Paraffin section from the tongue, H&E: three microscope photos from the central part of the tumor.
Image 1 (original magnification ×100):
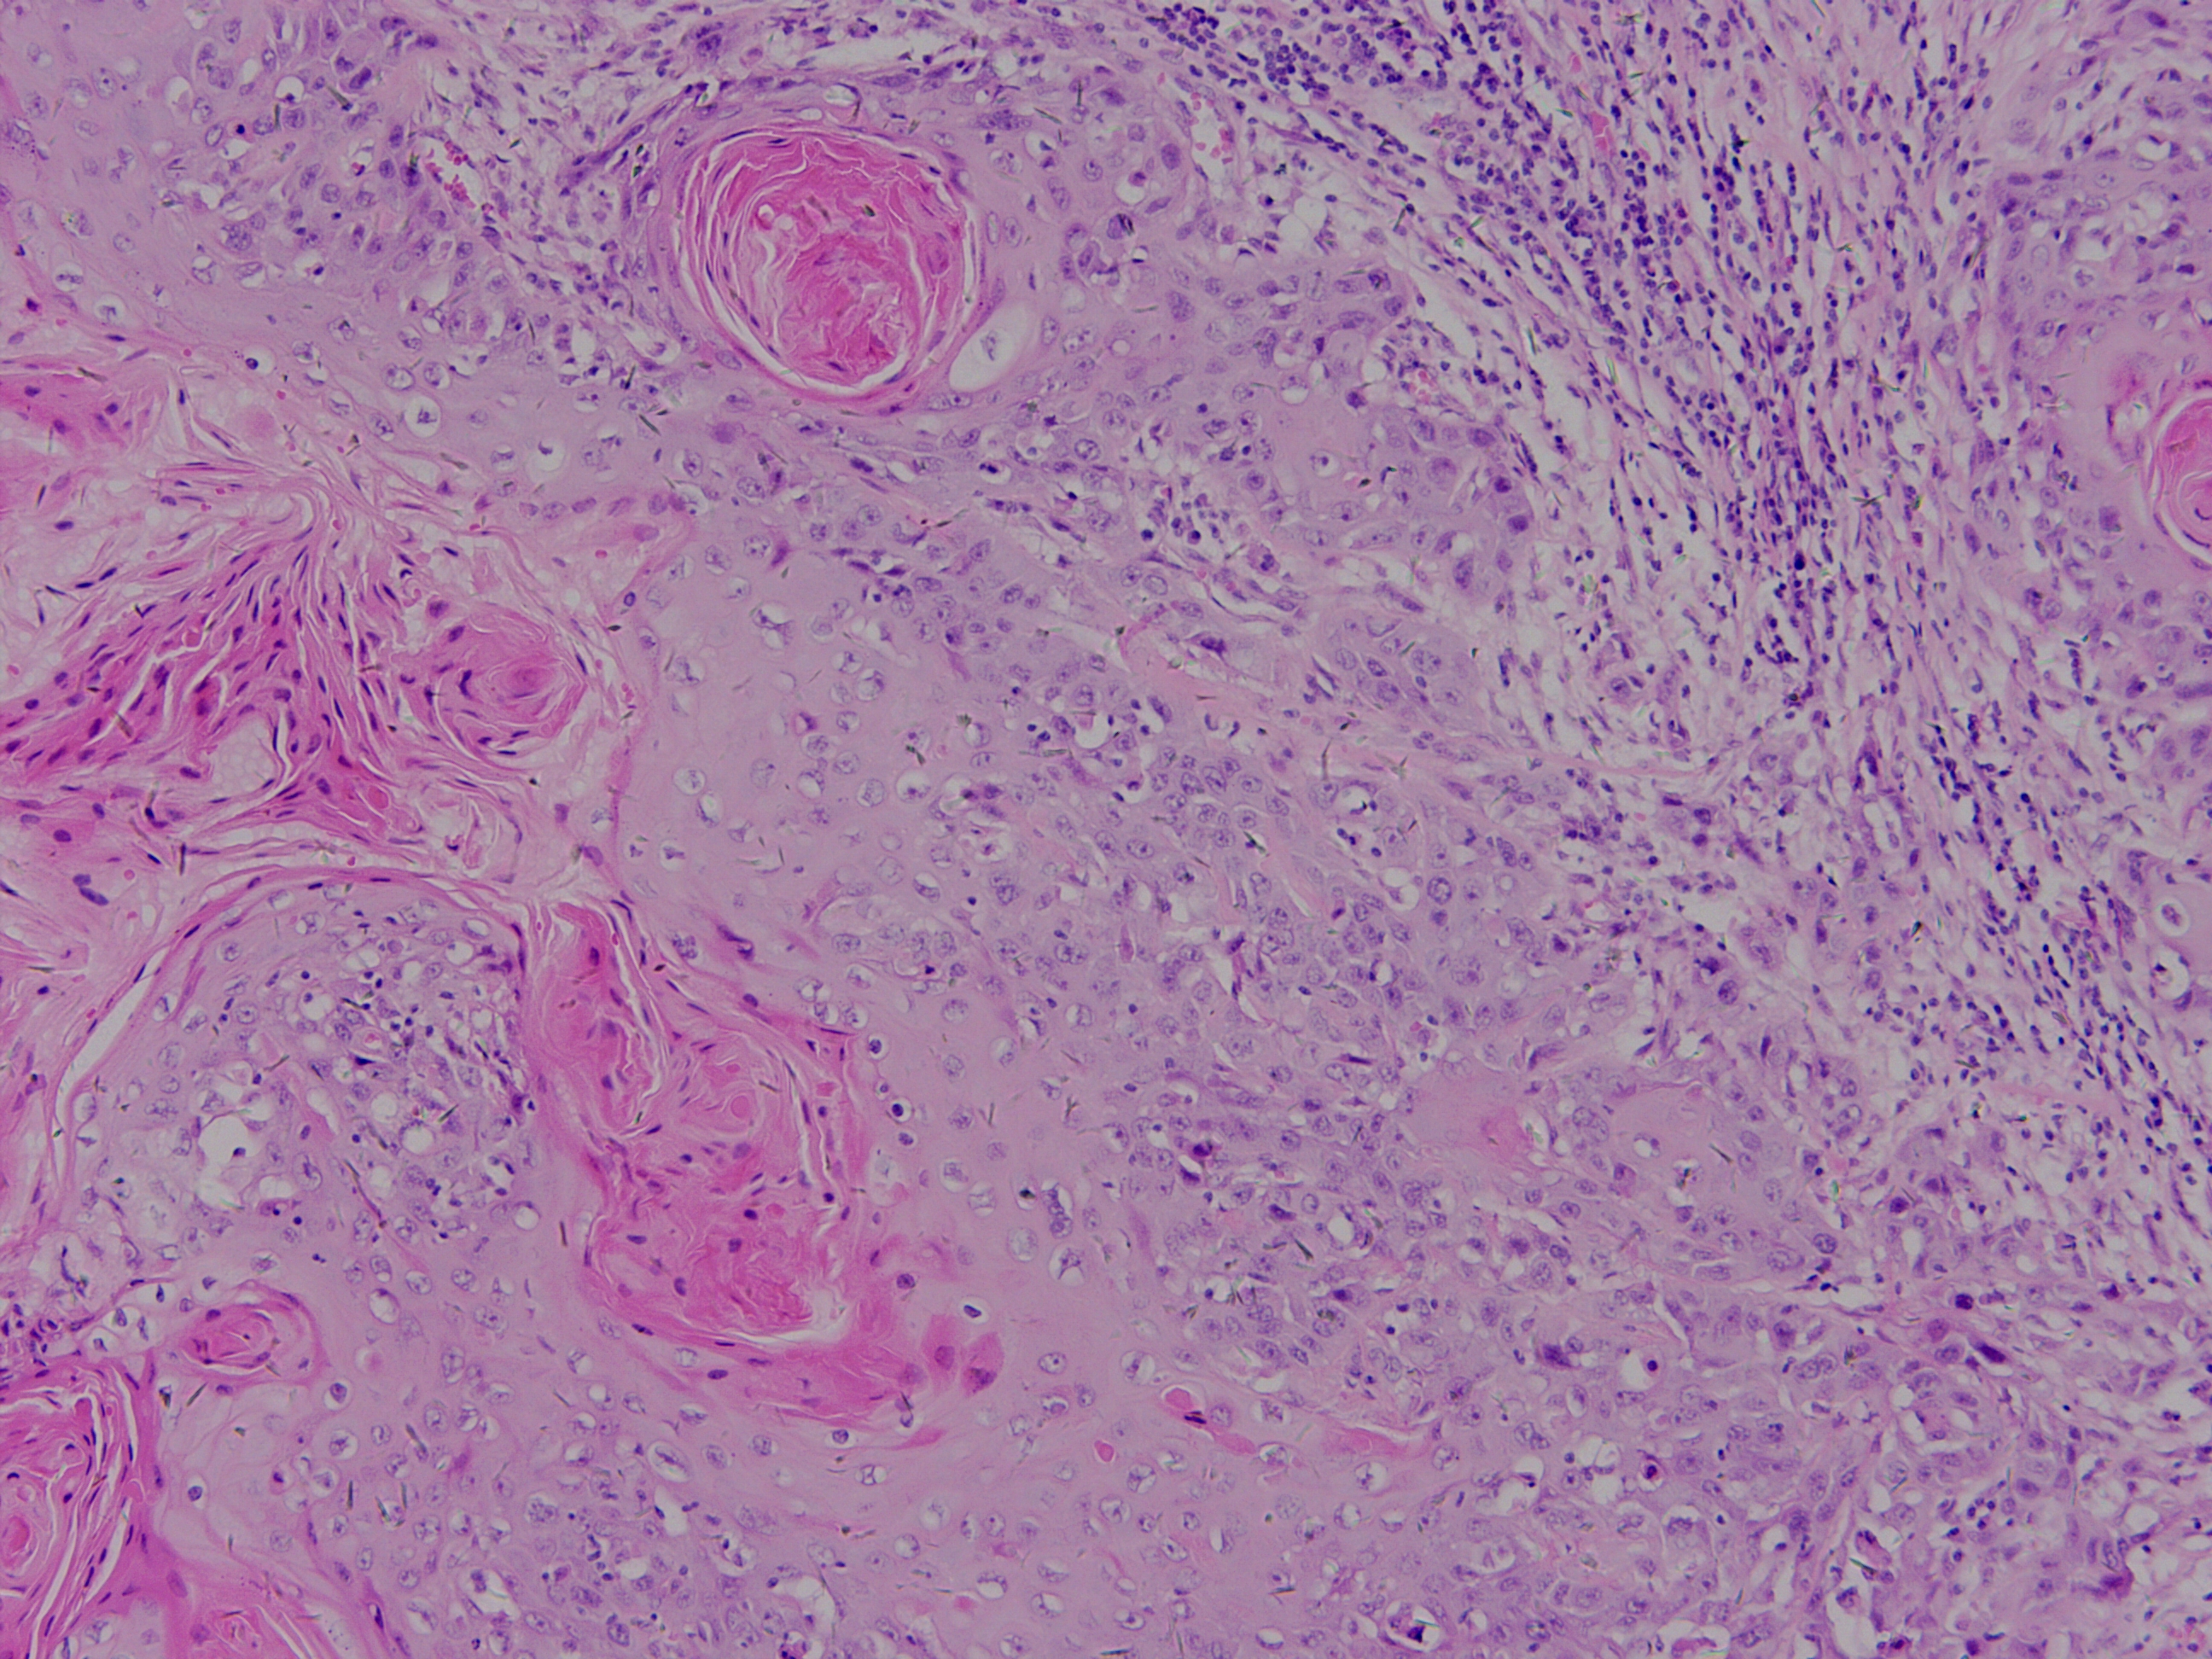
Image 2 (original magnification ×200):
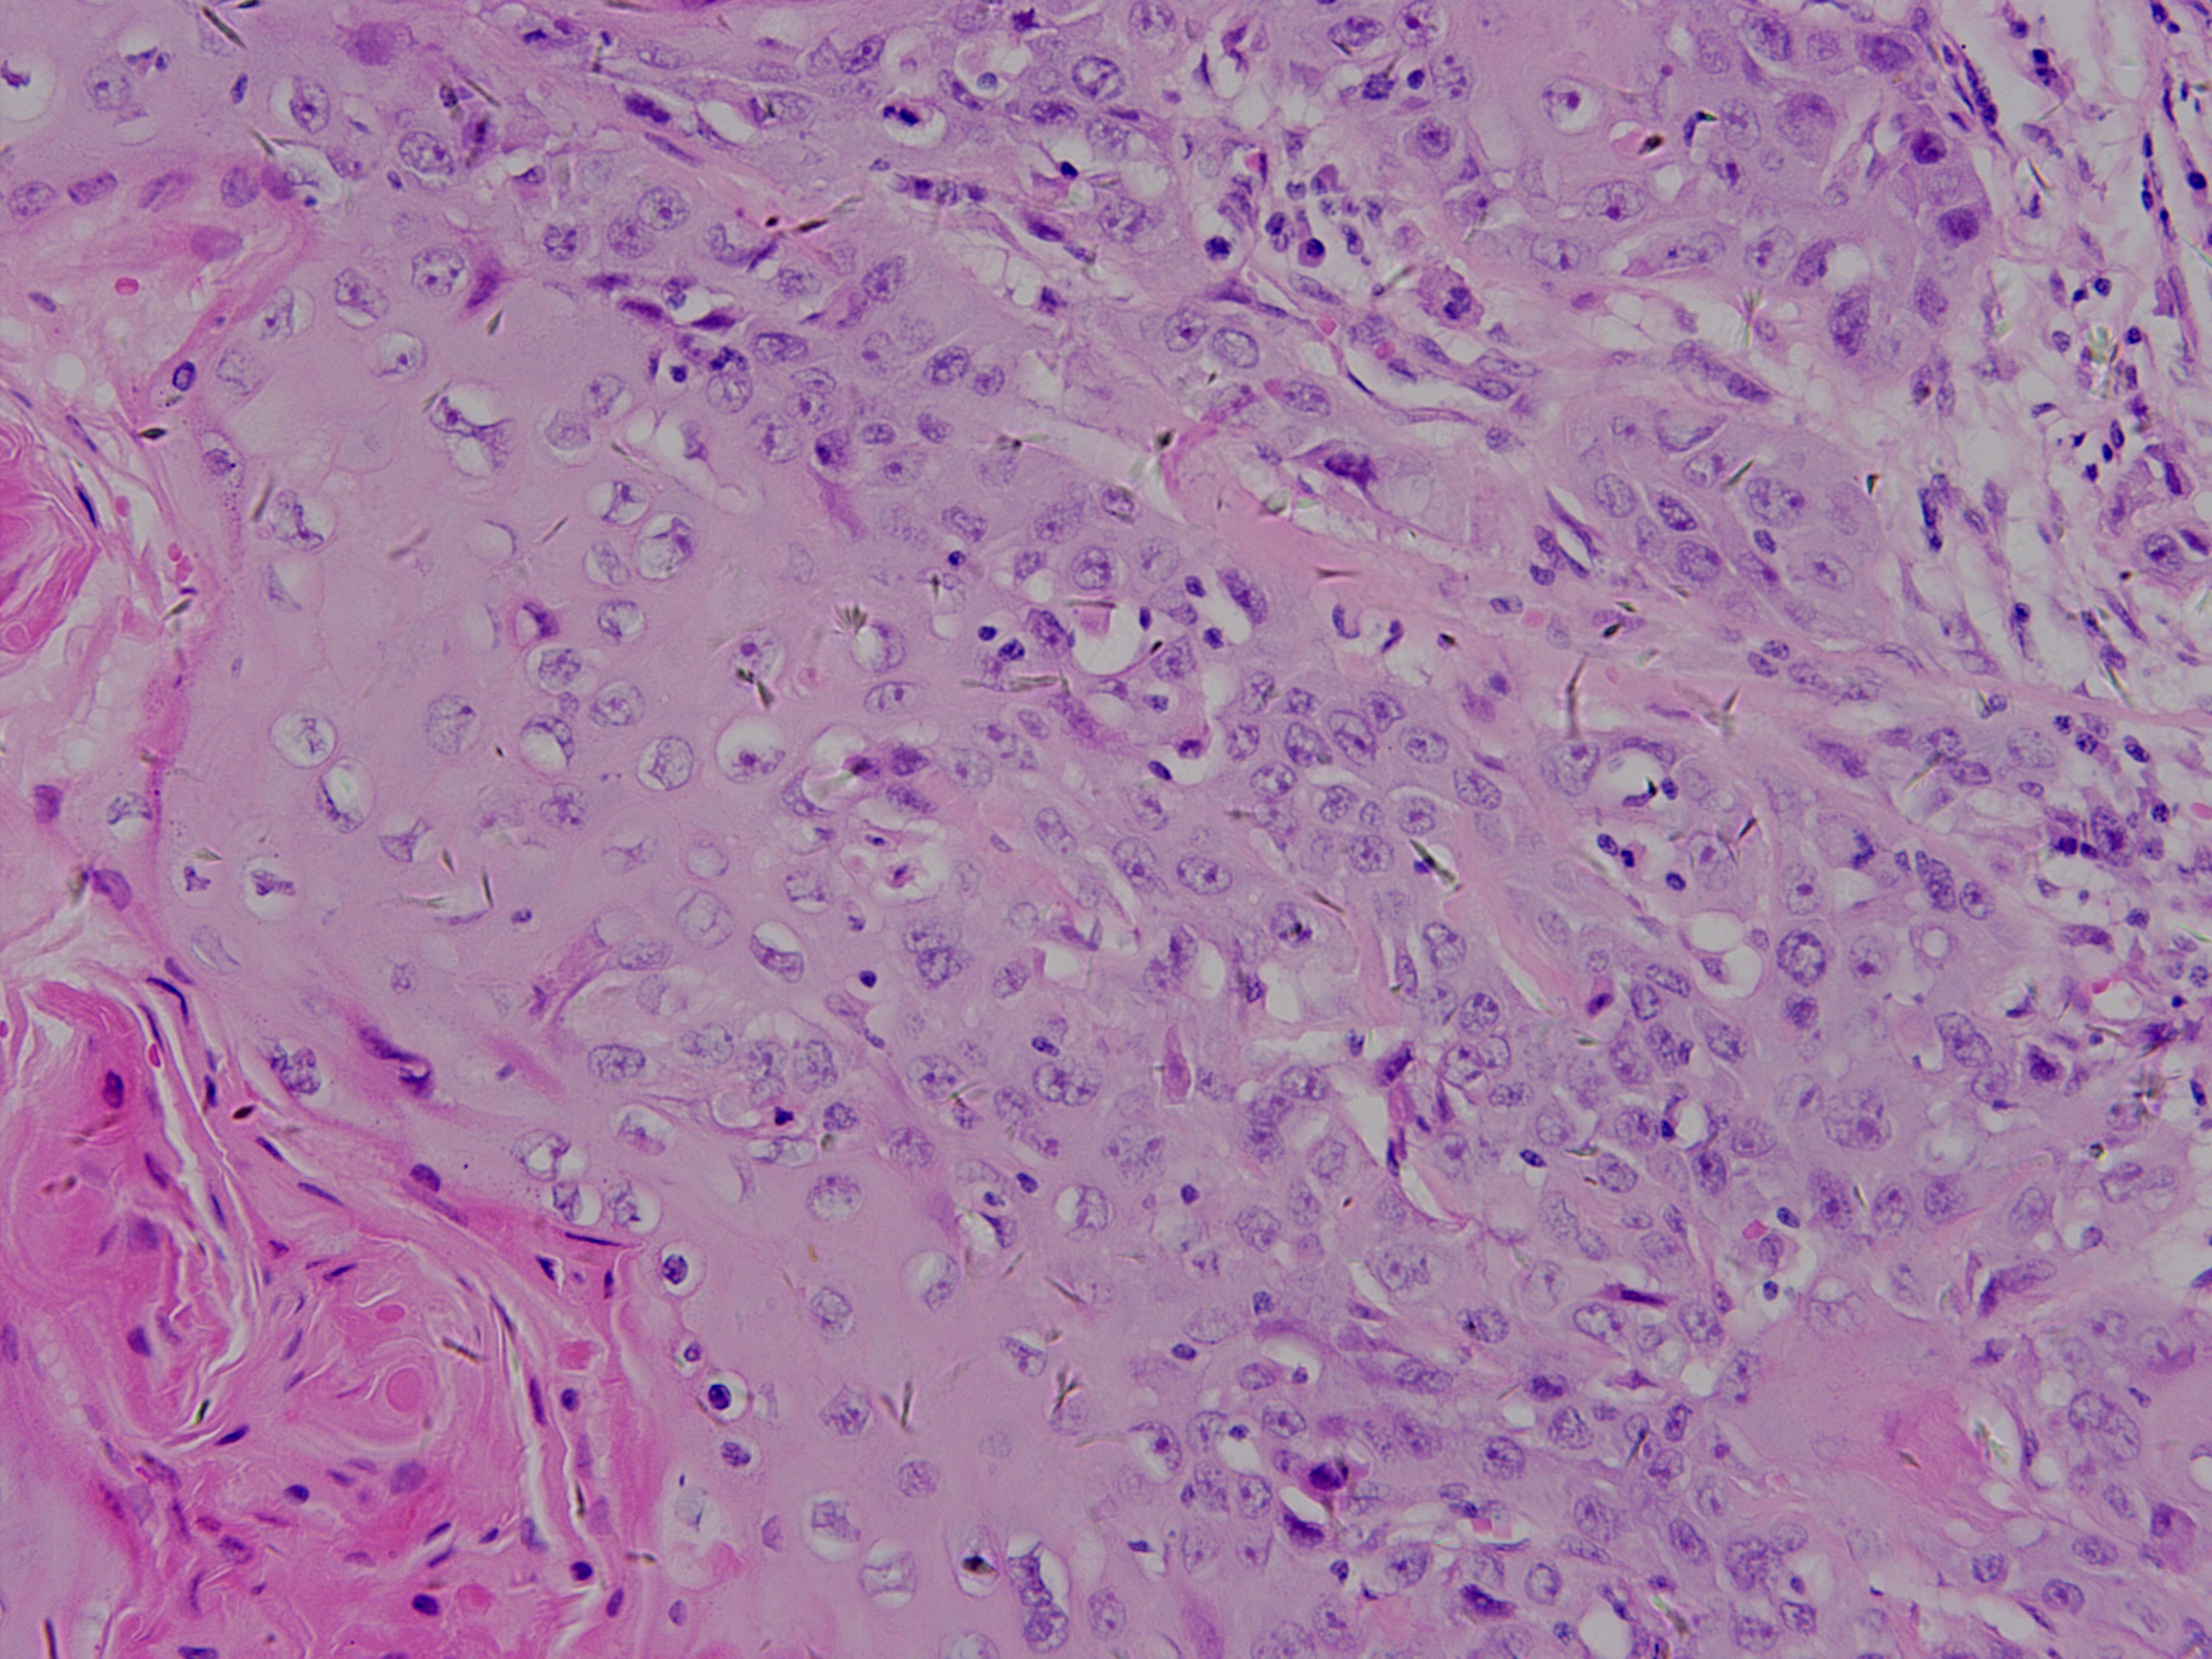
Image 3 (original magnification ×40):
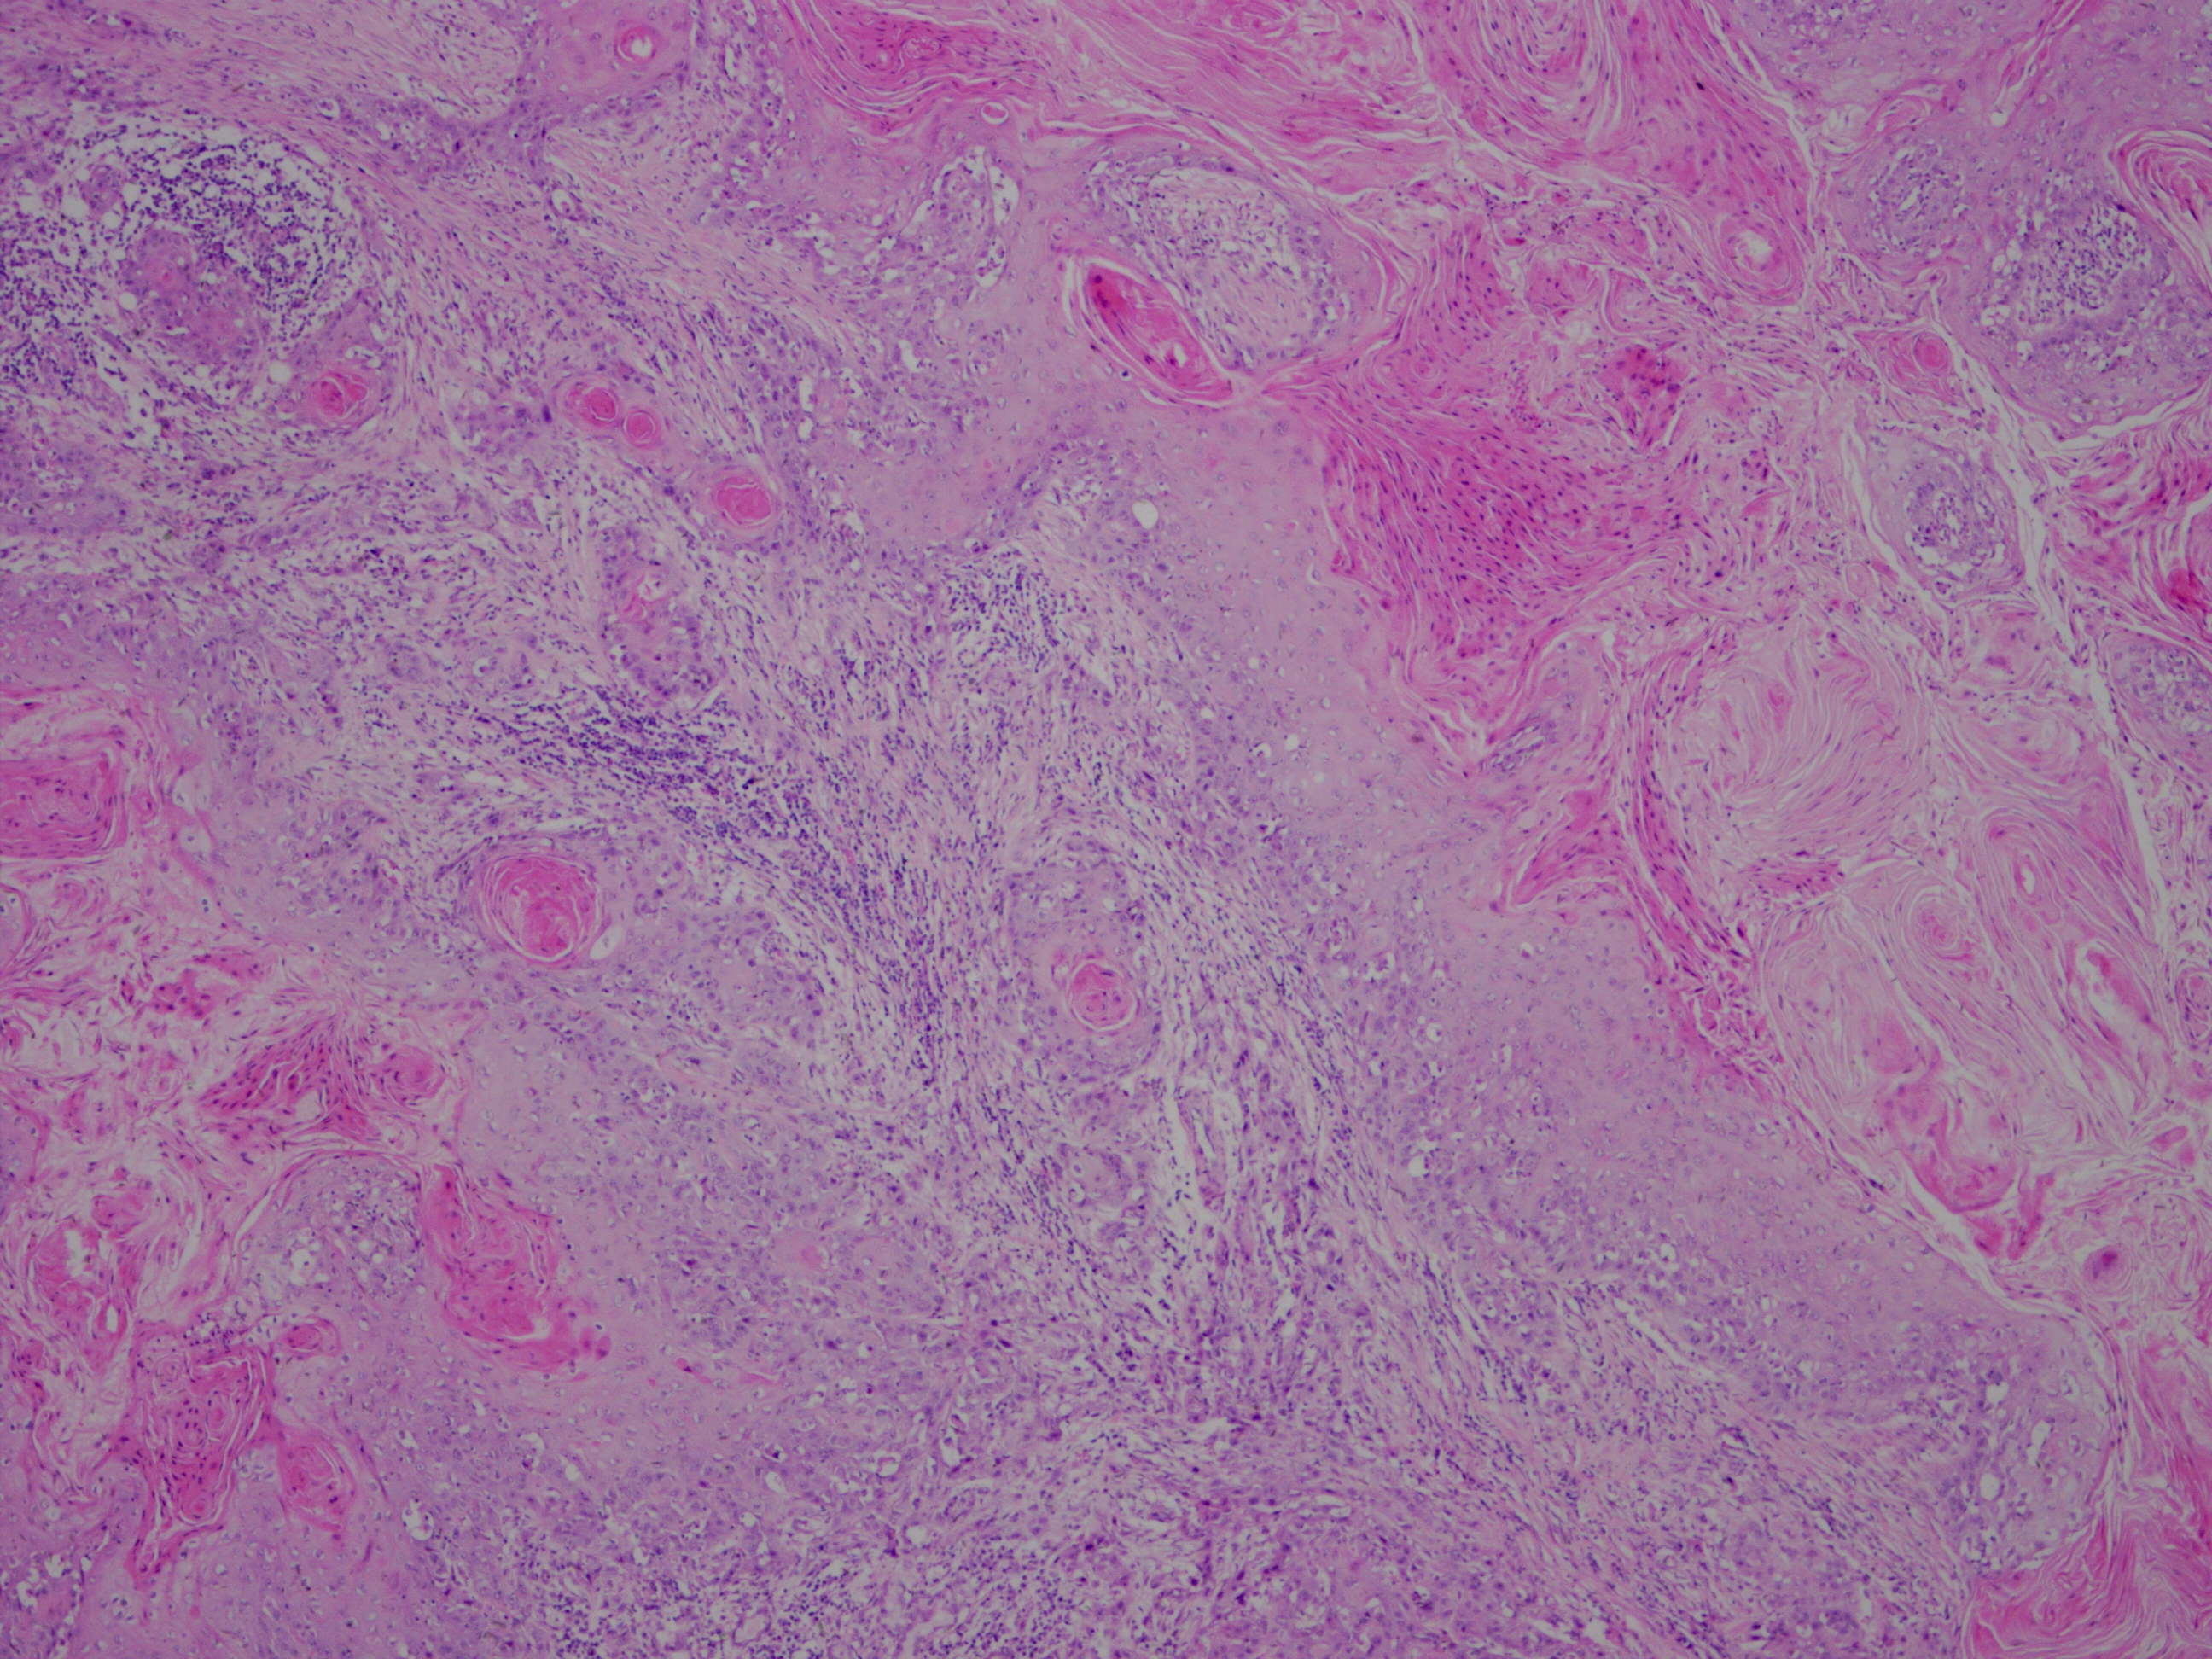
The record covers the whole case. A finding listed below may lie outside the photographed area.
The patient's tumor was reported as squamous cell carcinoma, poorly differentiated. The patient's record lists perineural invasion and lymph node metastasis. The record does not list vascular invasion. The record gives the surgical margin as negative.